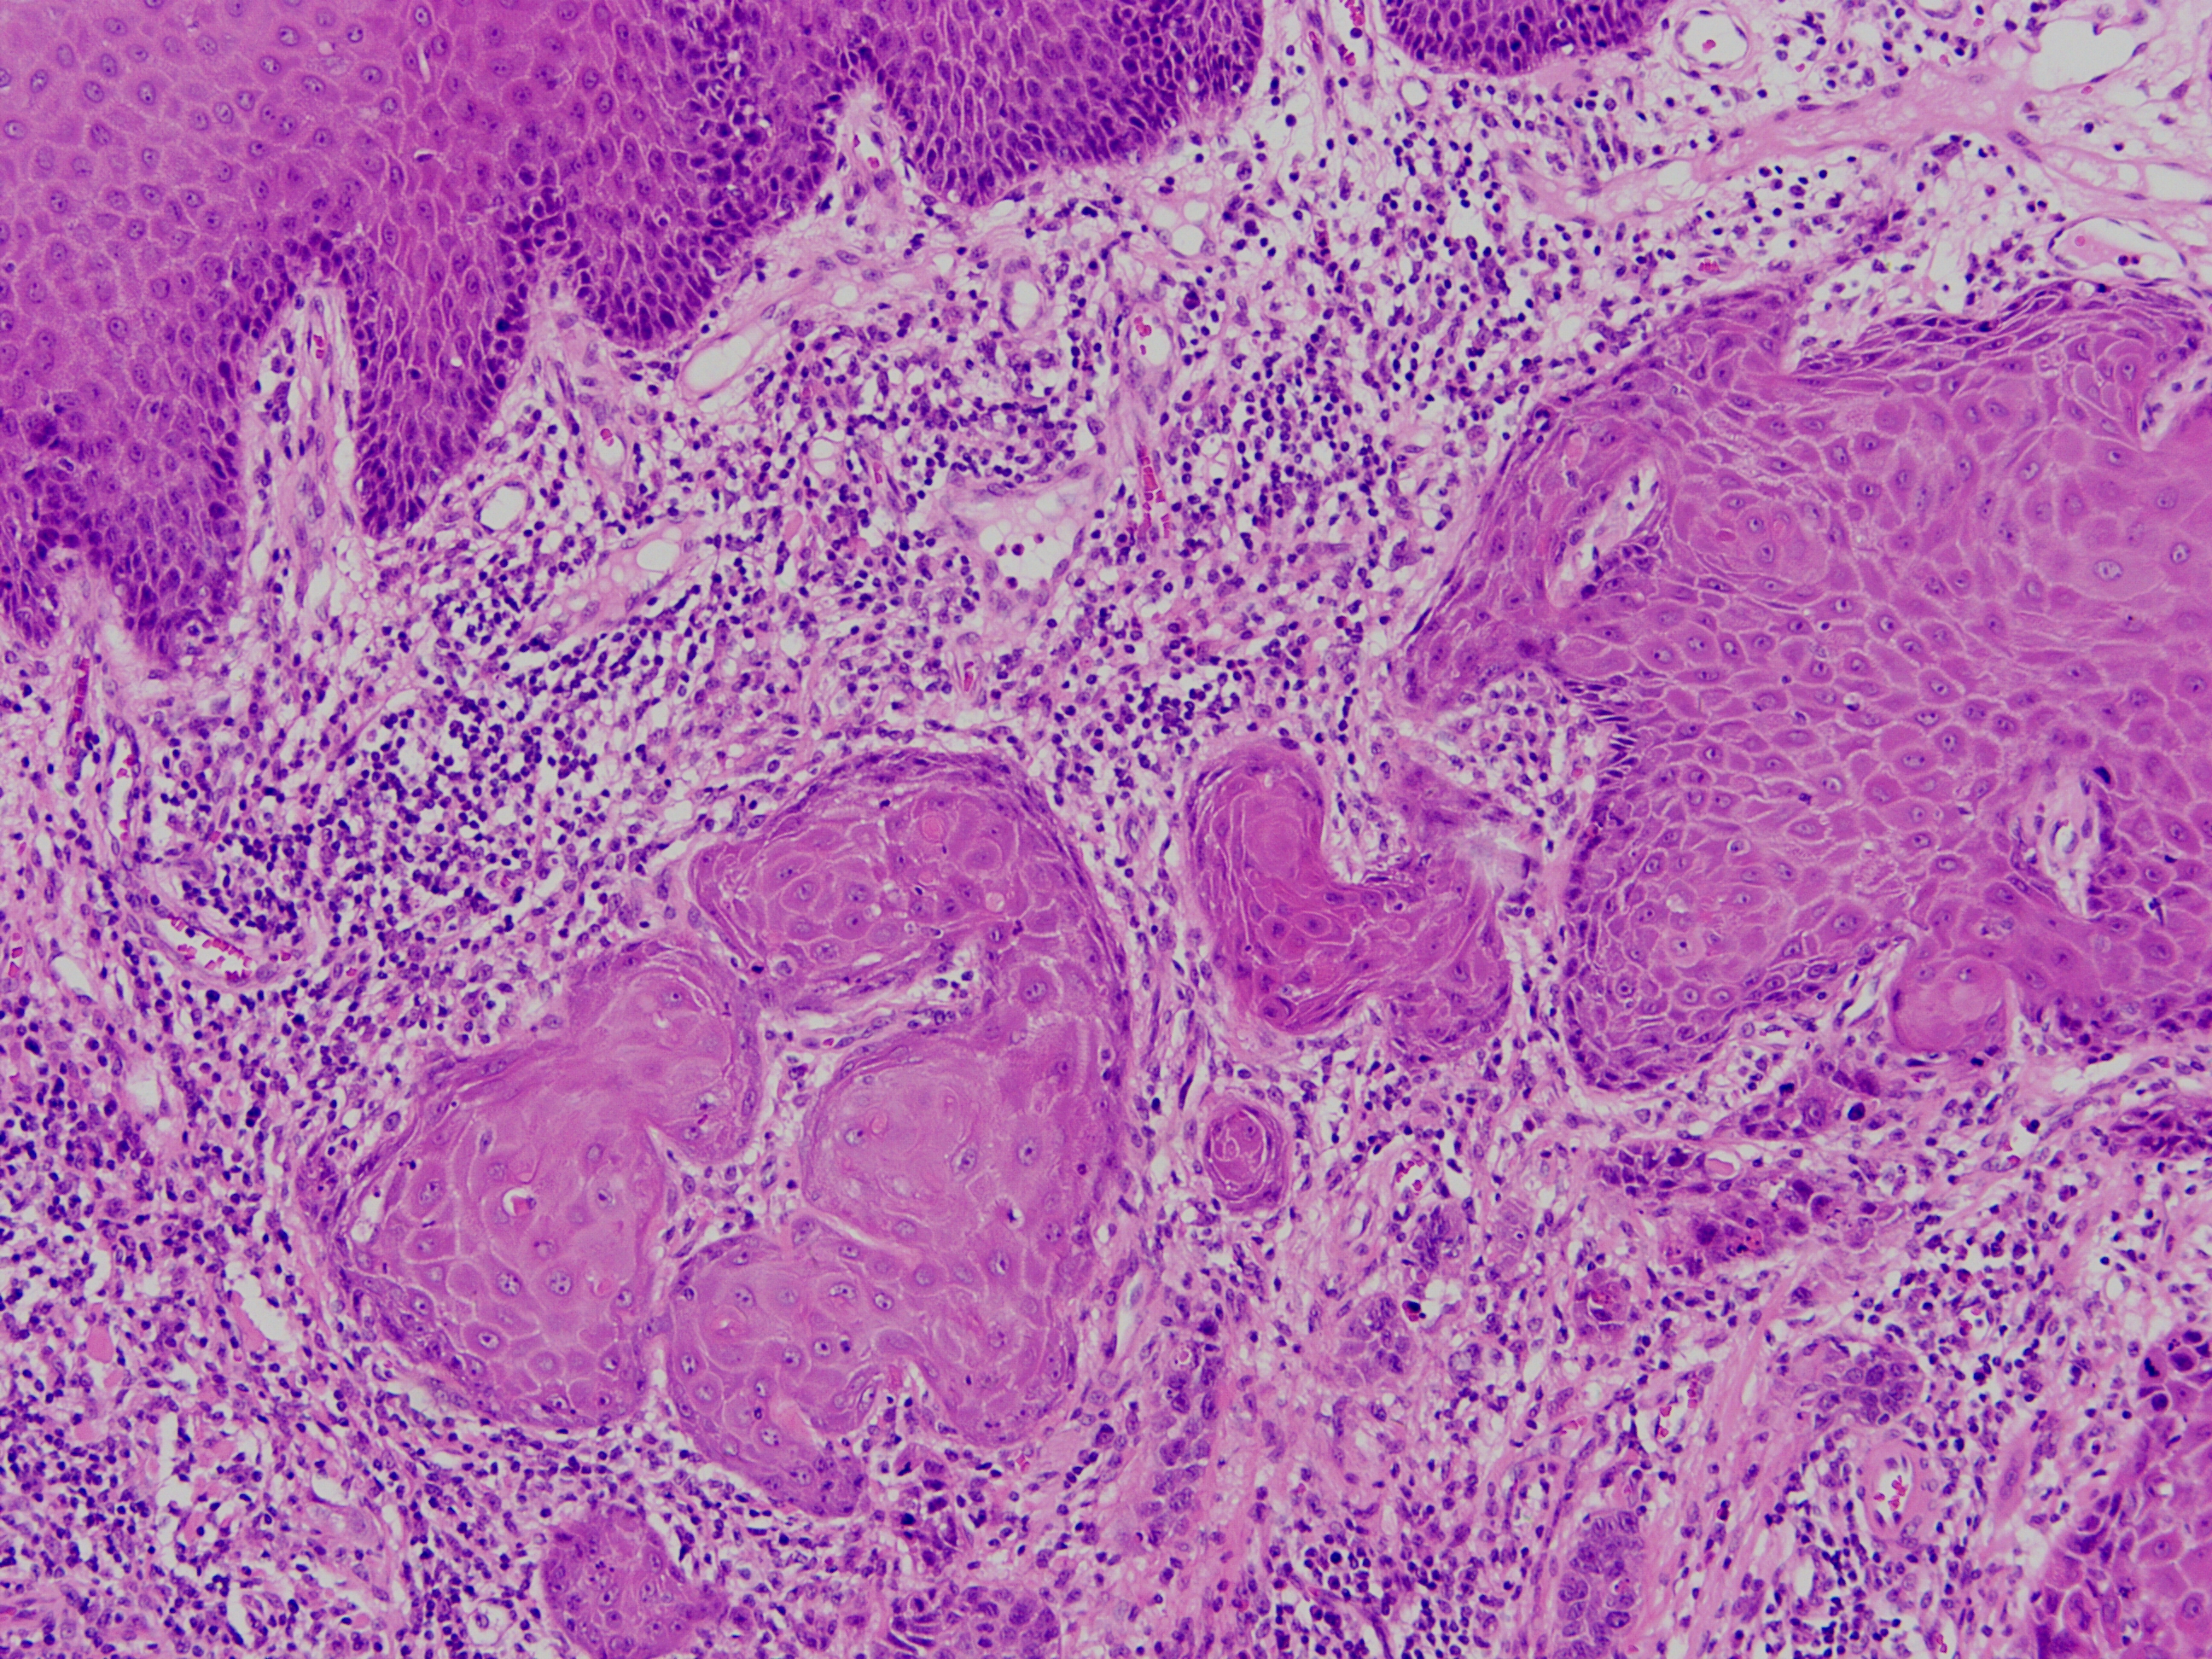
Above: original magnification ×100.
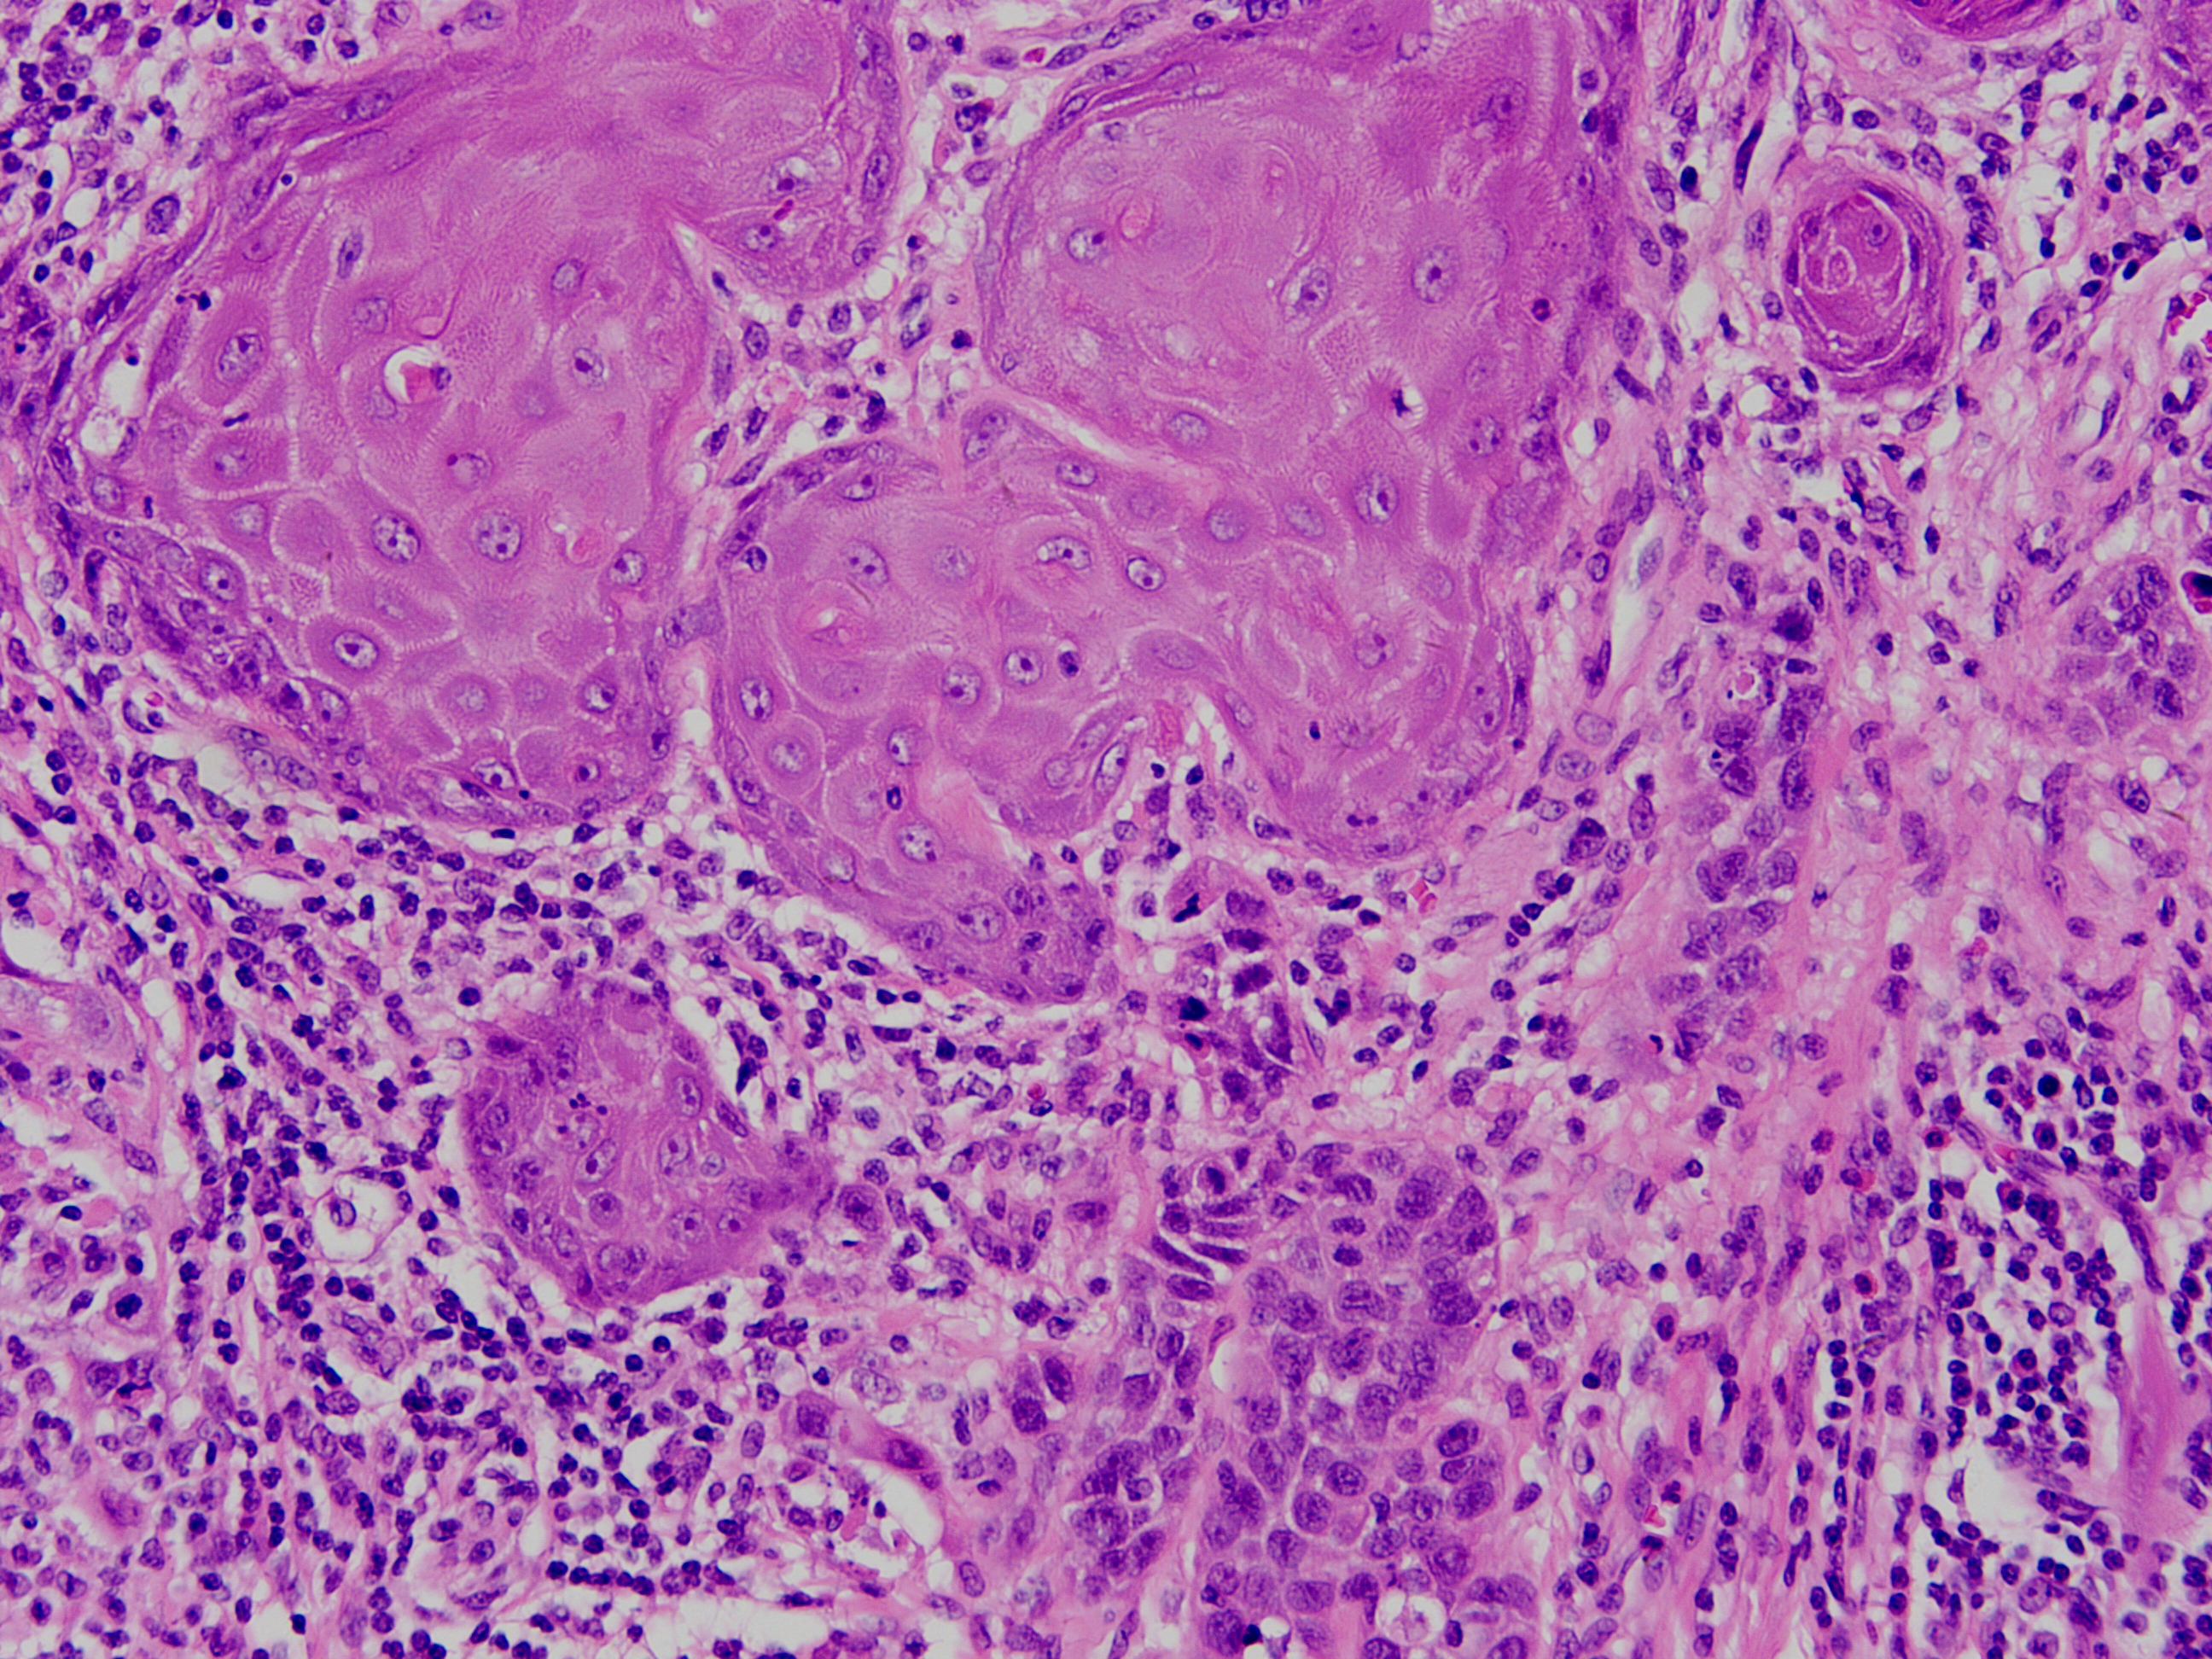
Above: original magnification ×200.
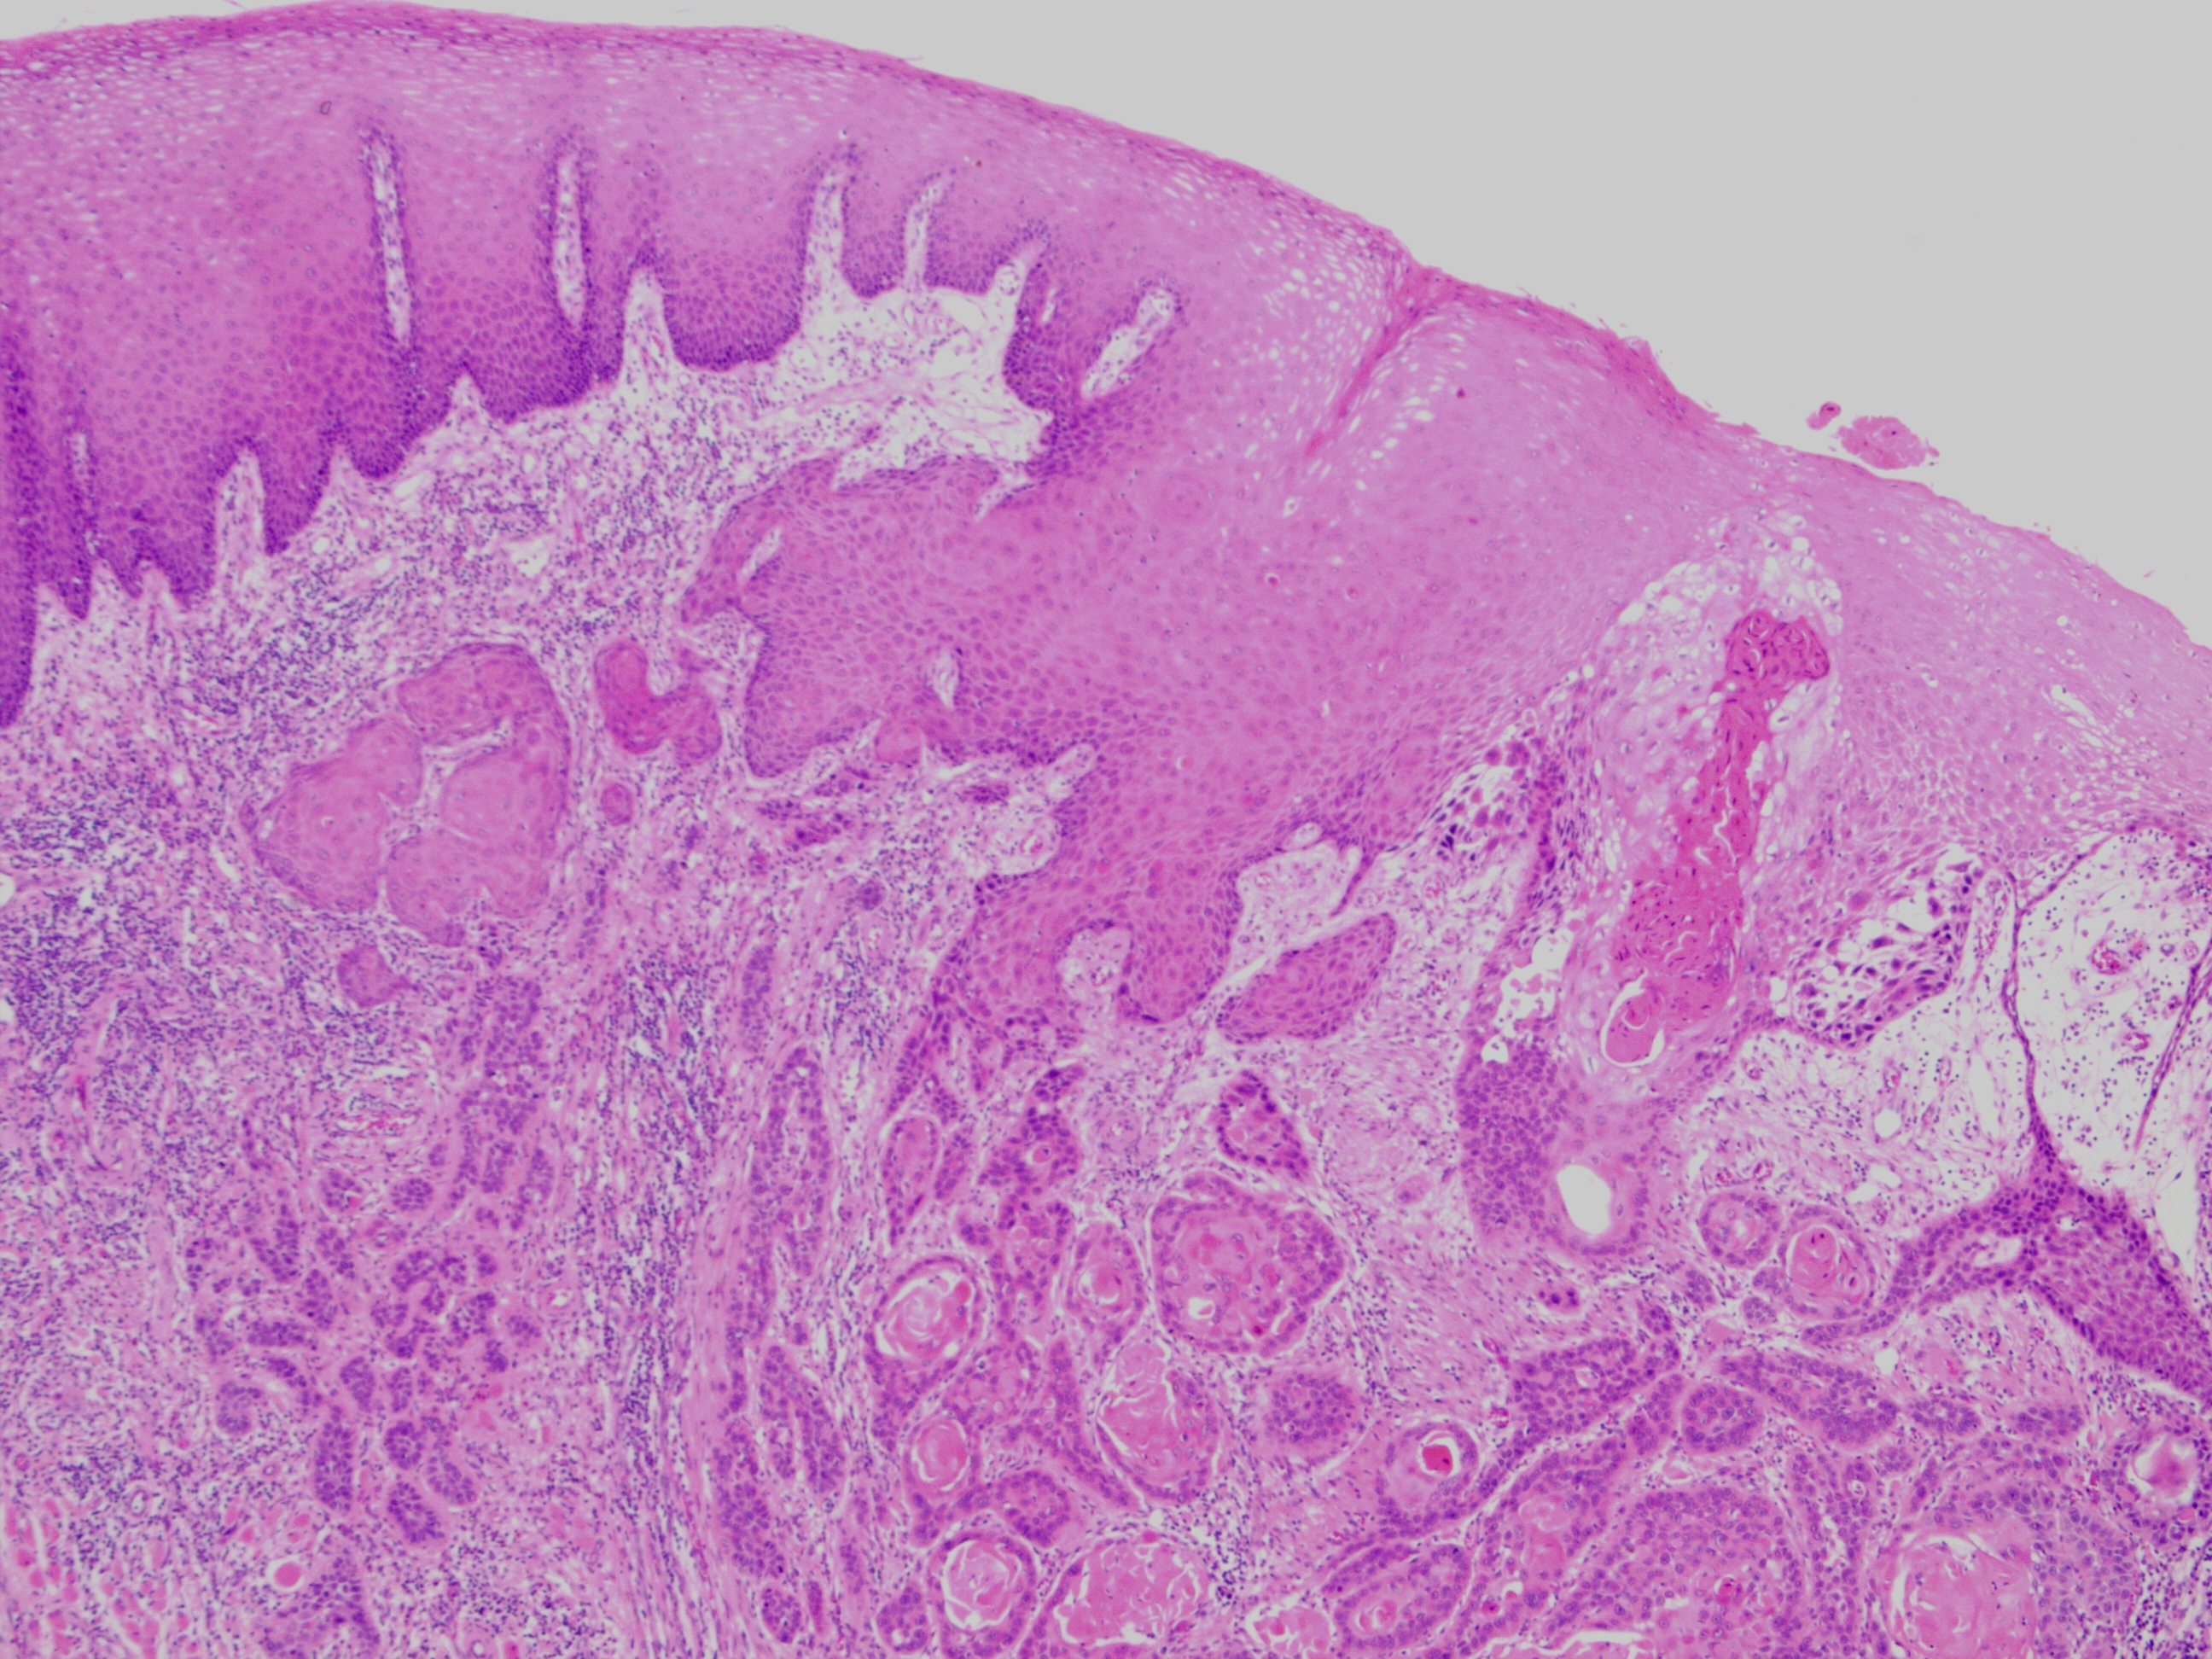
Above: original magnification ×40.
Light microscopy, hematoxylin and eosin stain, tissue from the tongue. In view is the lesion.
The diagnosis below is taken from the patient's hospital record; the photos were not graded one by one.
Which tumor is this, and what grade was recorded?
Oral squamous cell carcinoma, moderately differentiated.